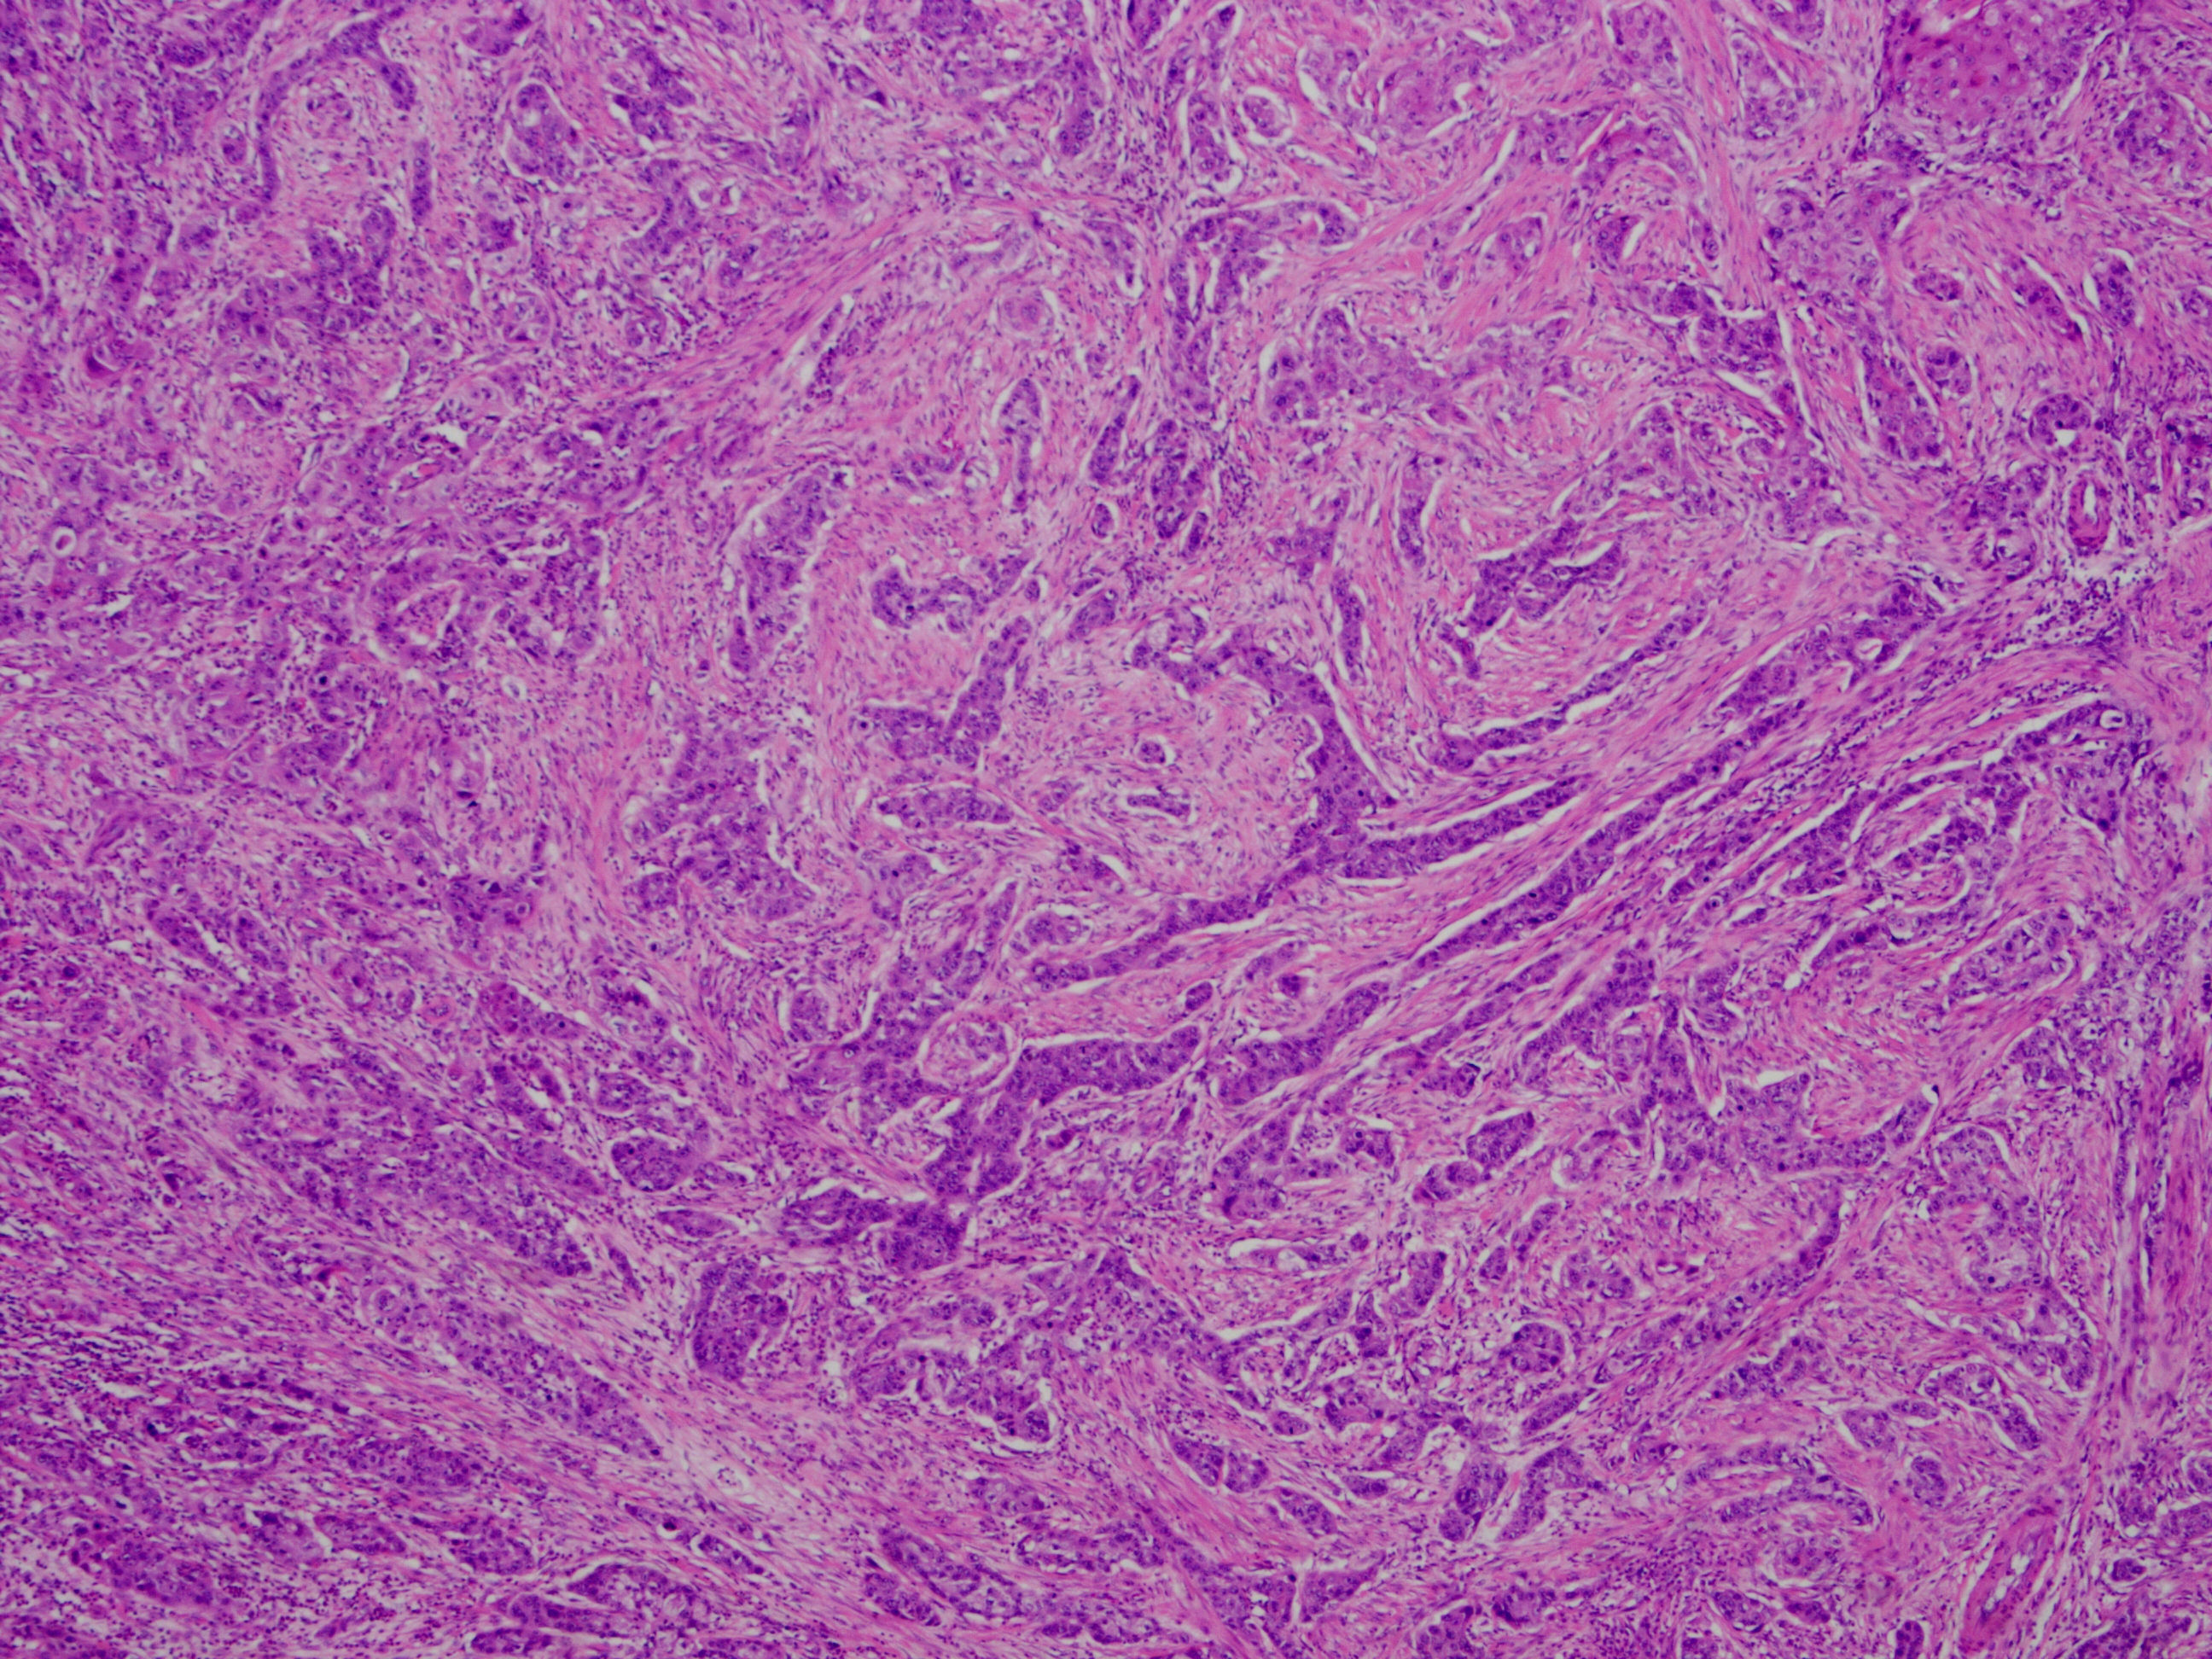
Image 1: H&E stain, original magnification ×40.
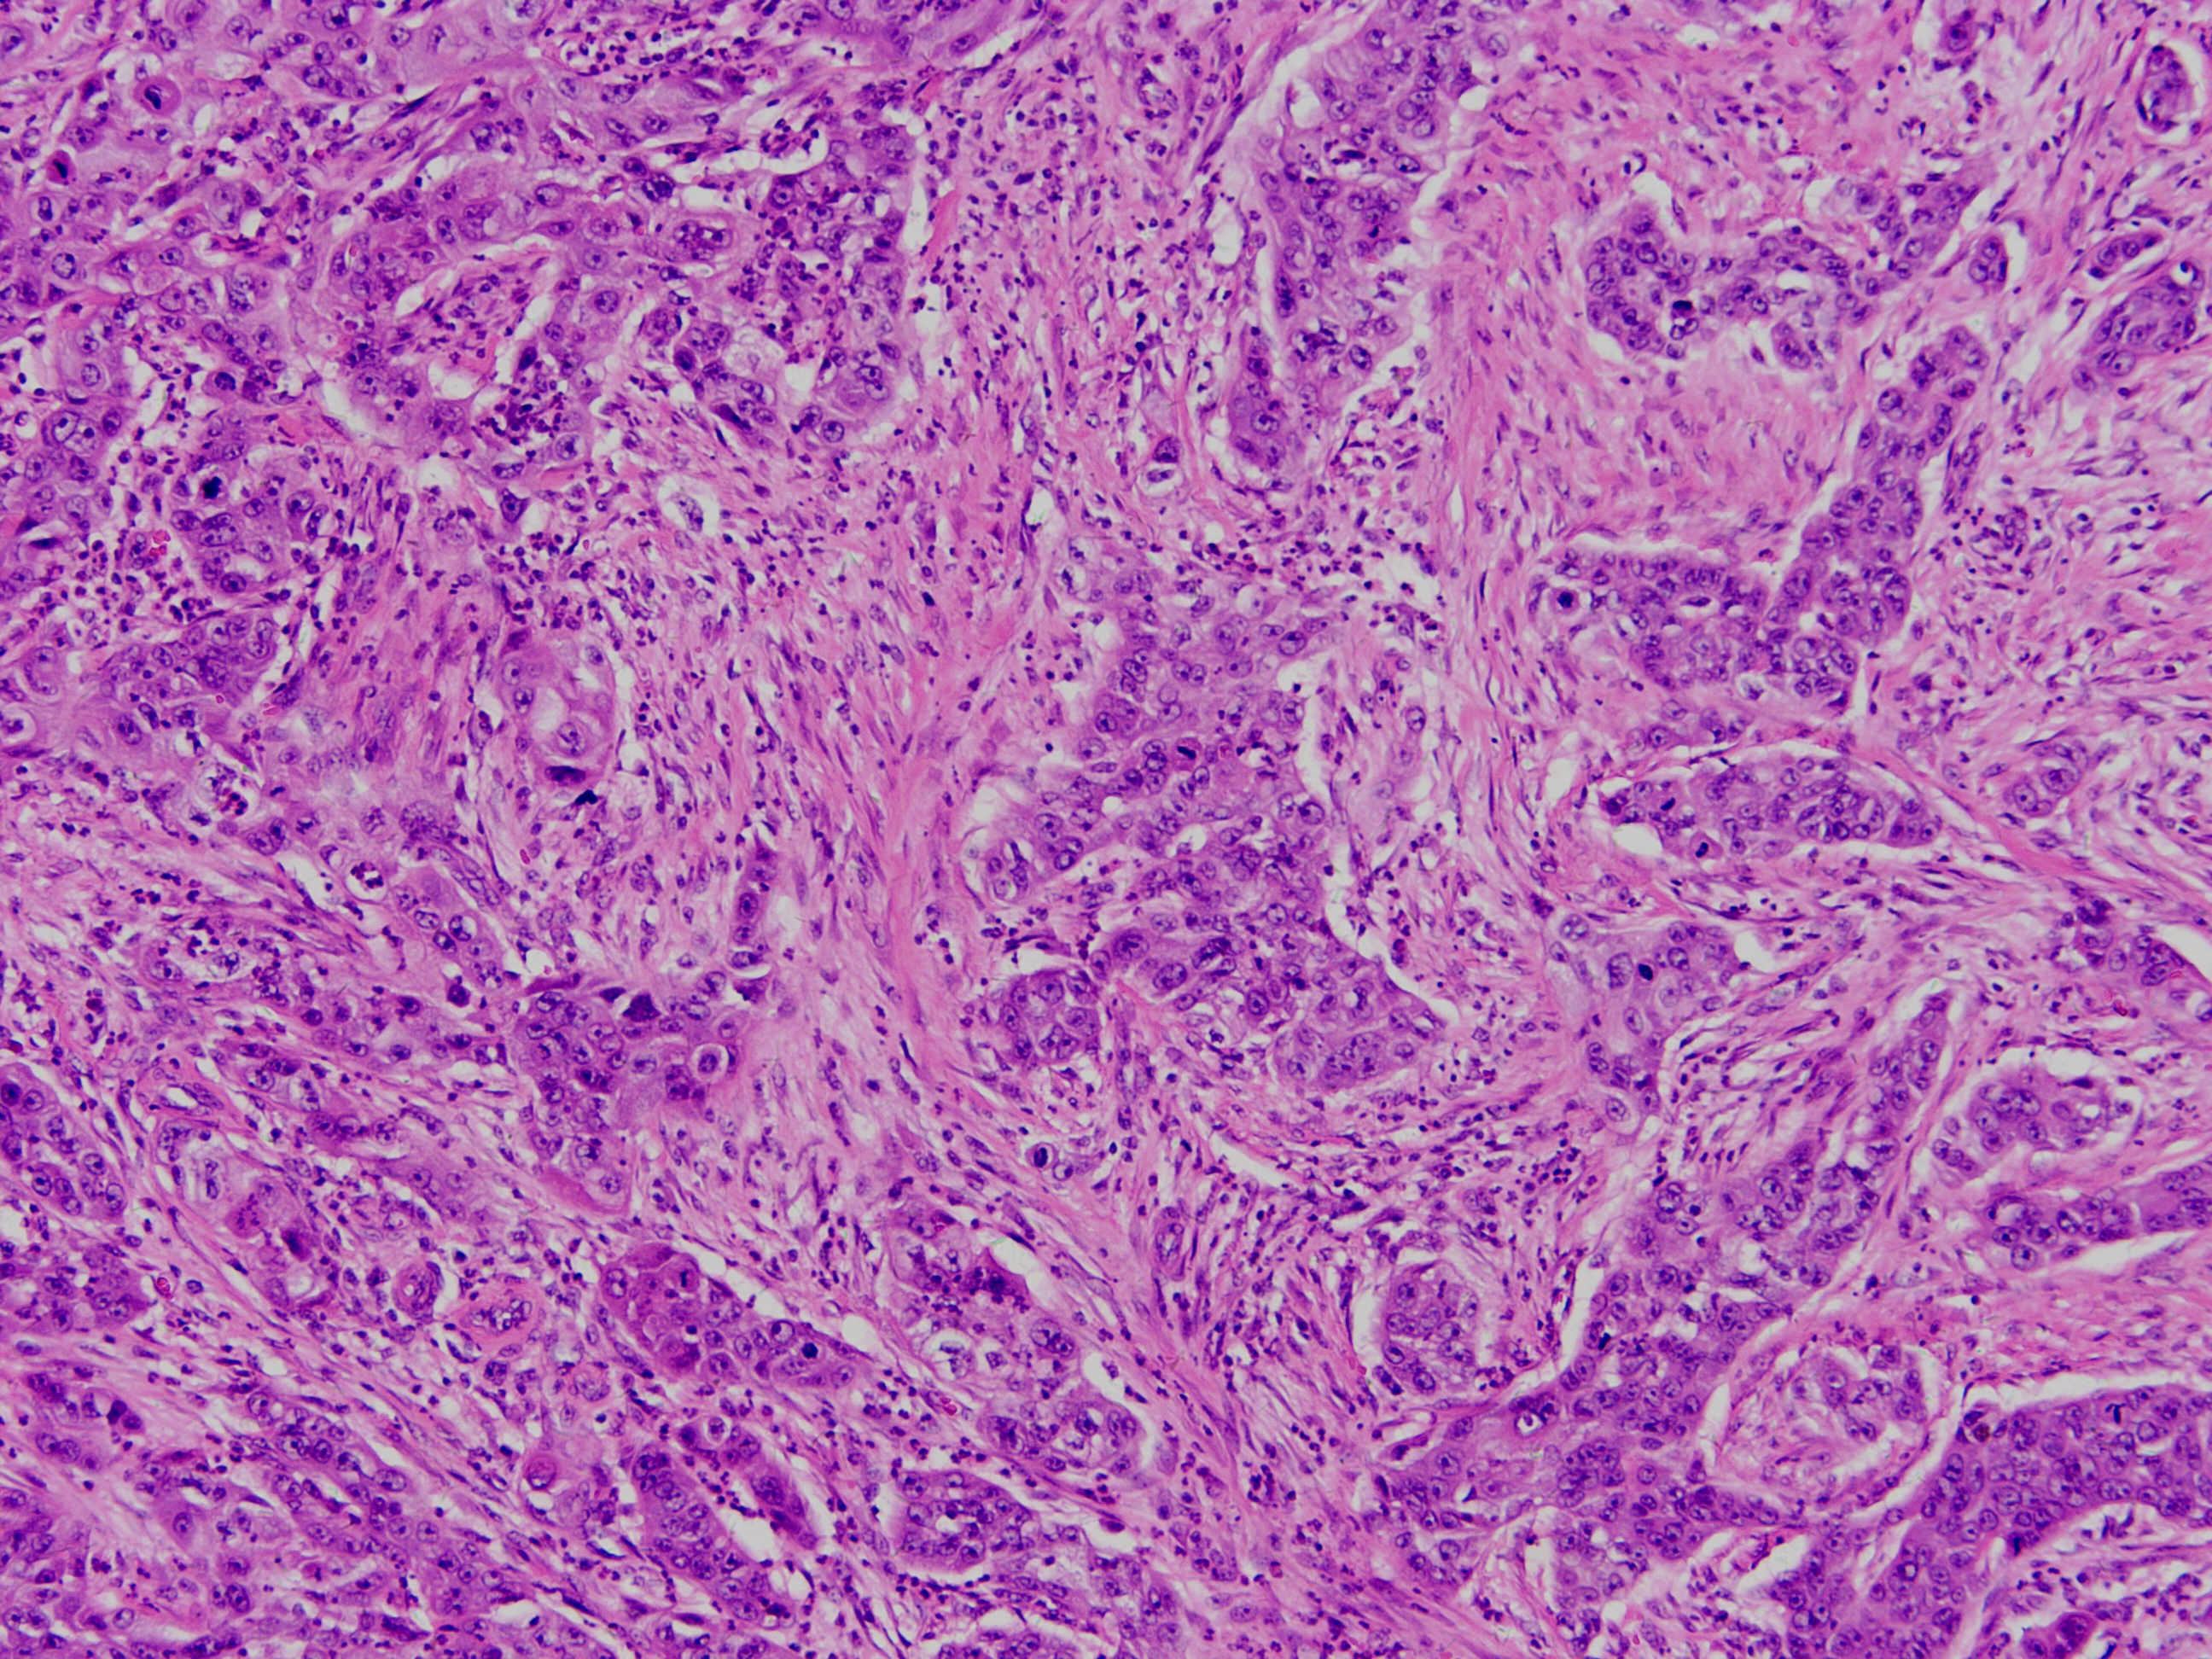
Image 2: H&E stain, original magnification ×100.
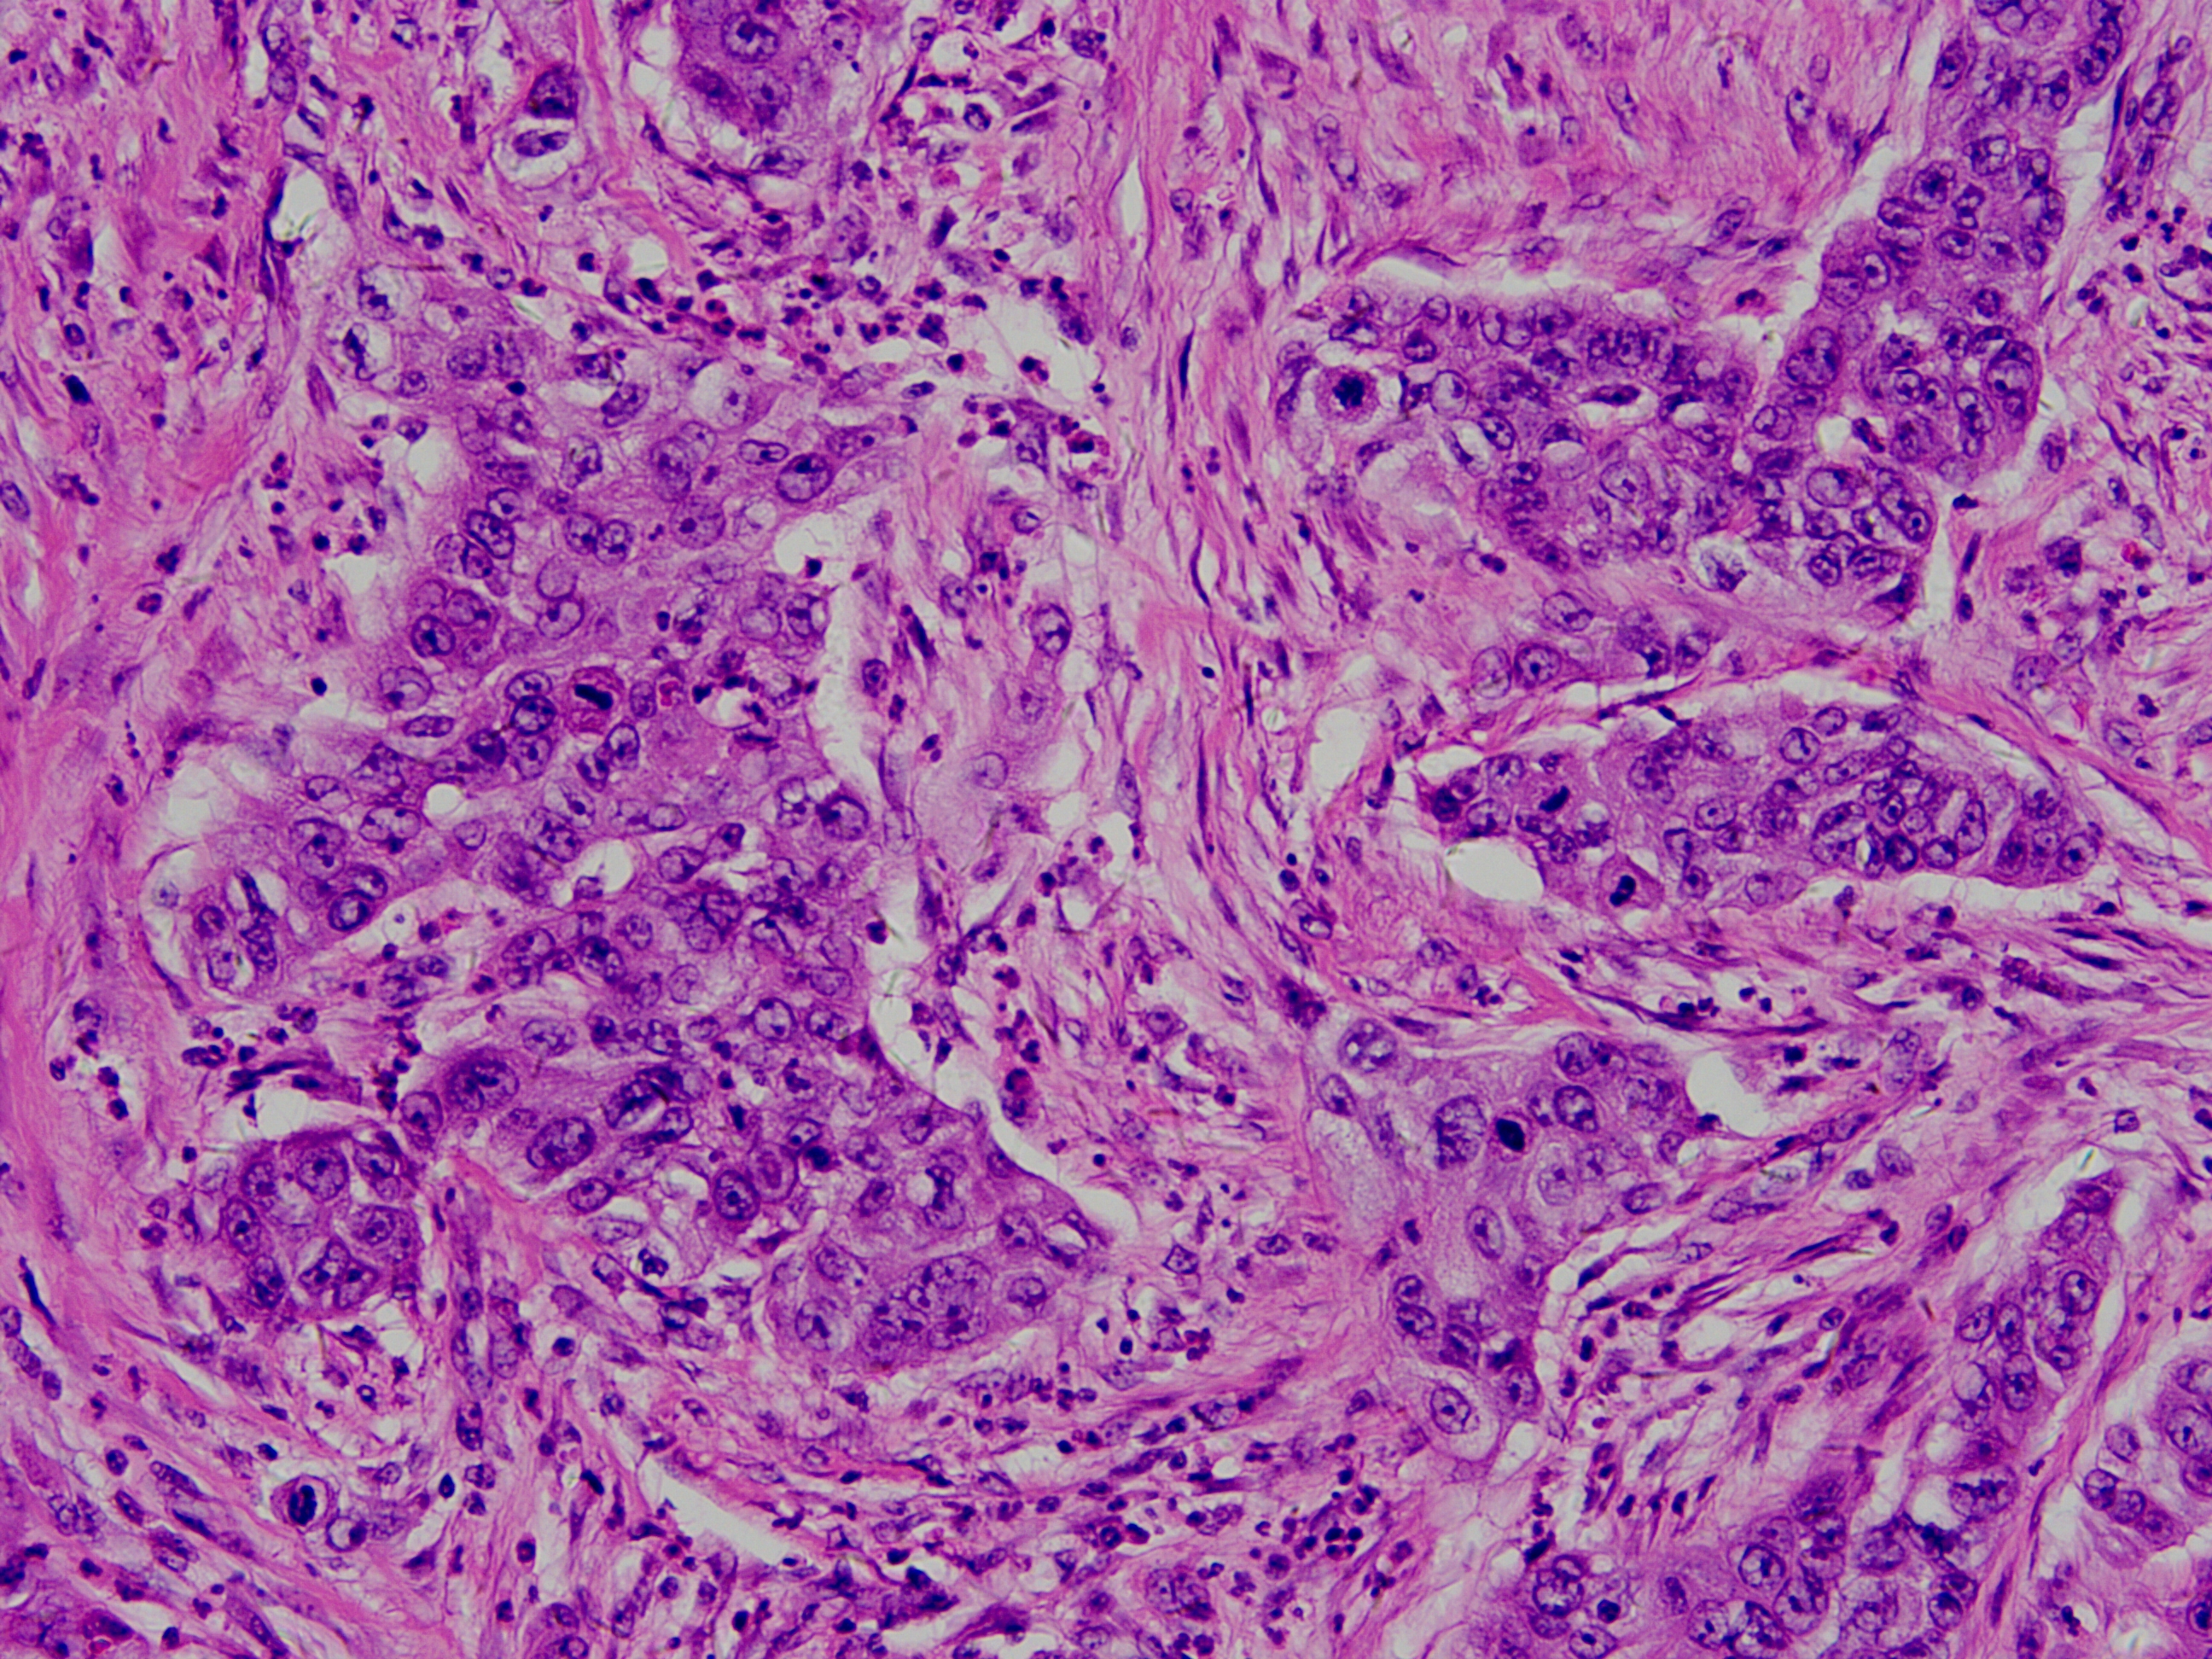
Image 3: H&E stain, original magnification ×200.
Hematoxylin and eosin section from the gingiva or jaw, with the center of the lesion photographed through the microscope.
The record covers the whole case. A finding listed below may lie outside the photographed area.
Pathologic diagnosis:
Squamous cell carcinoma, poorly differentiated.
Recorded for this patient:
The record notes vascular invasion, perineural invasion and metastasis to head and neck lymph nodes. The resection margin was recorded as clear of tumor.